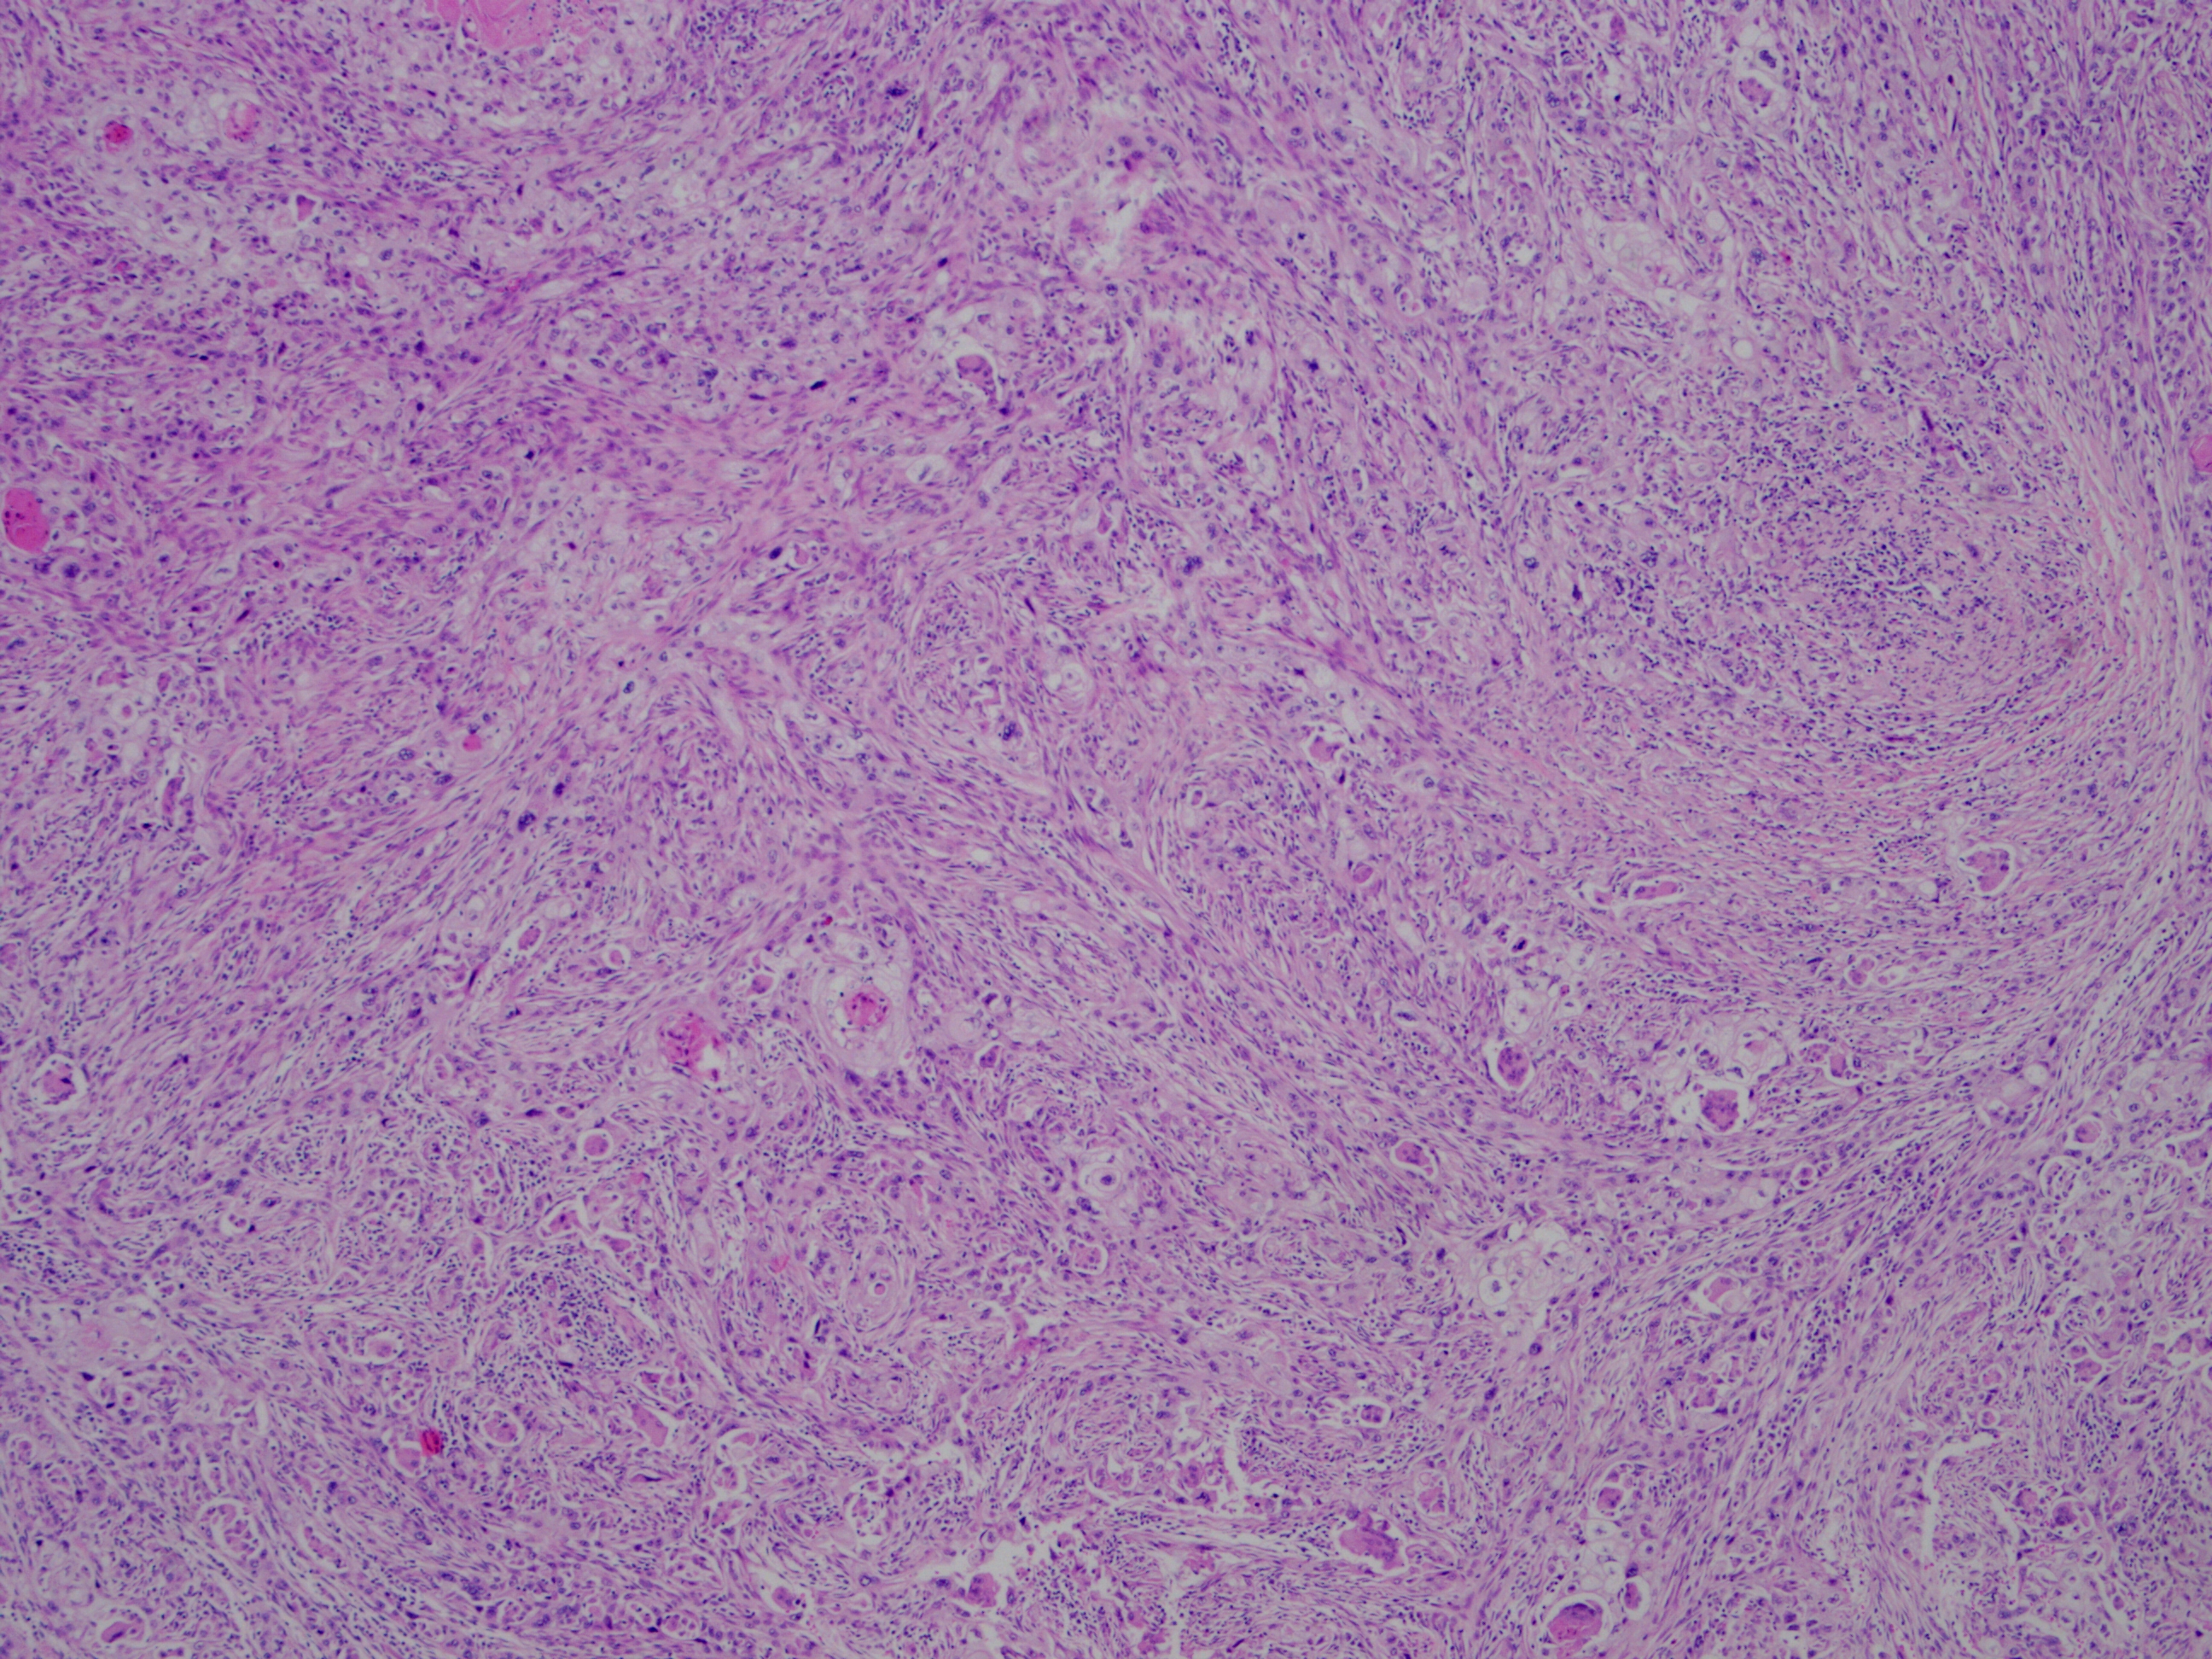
Image 1: H&E stain, 4x objective.
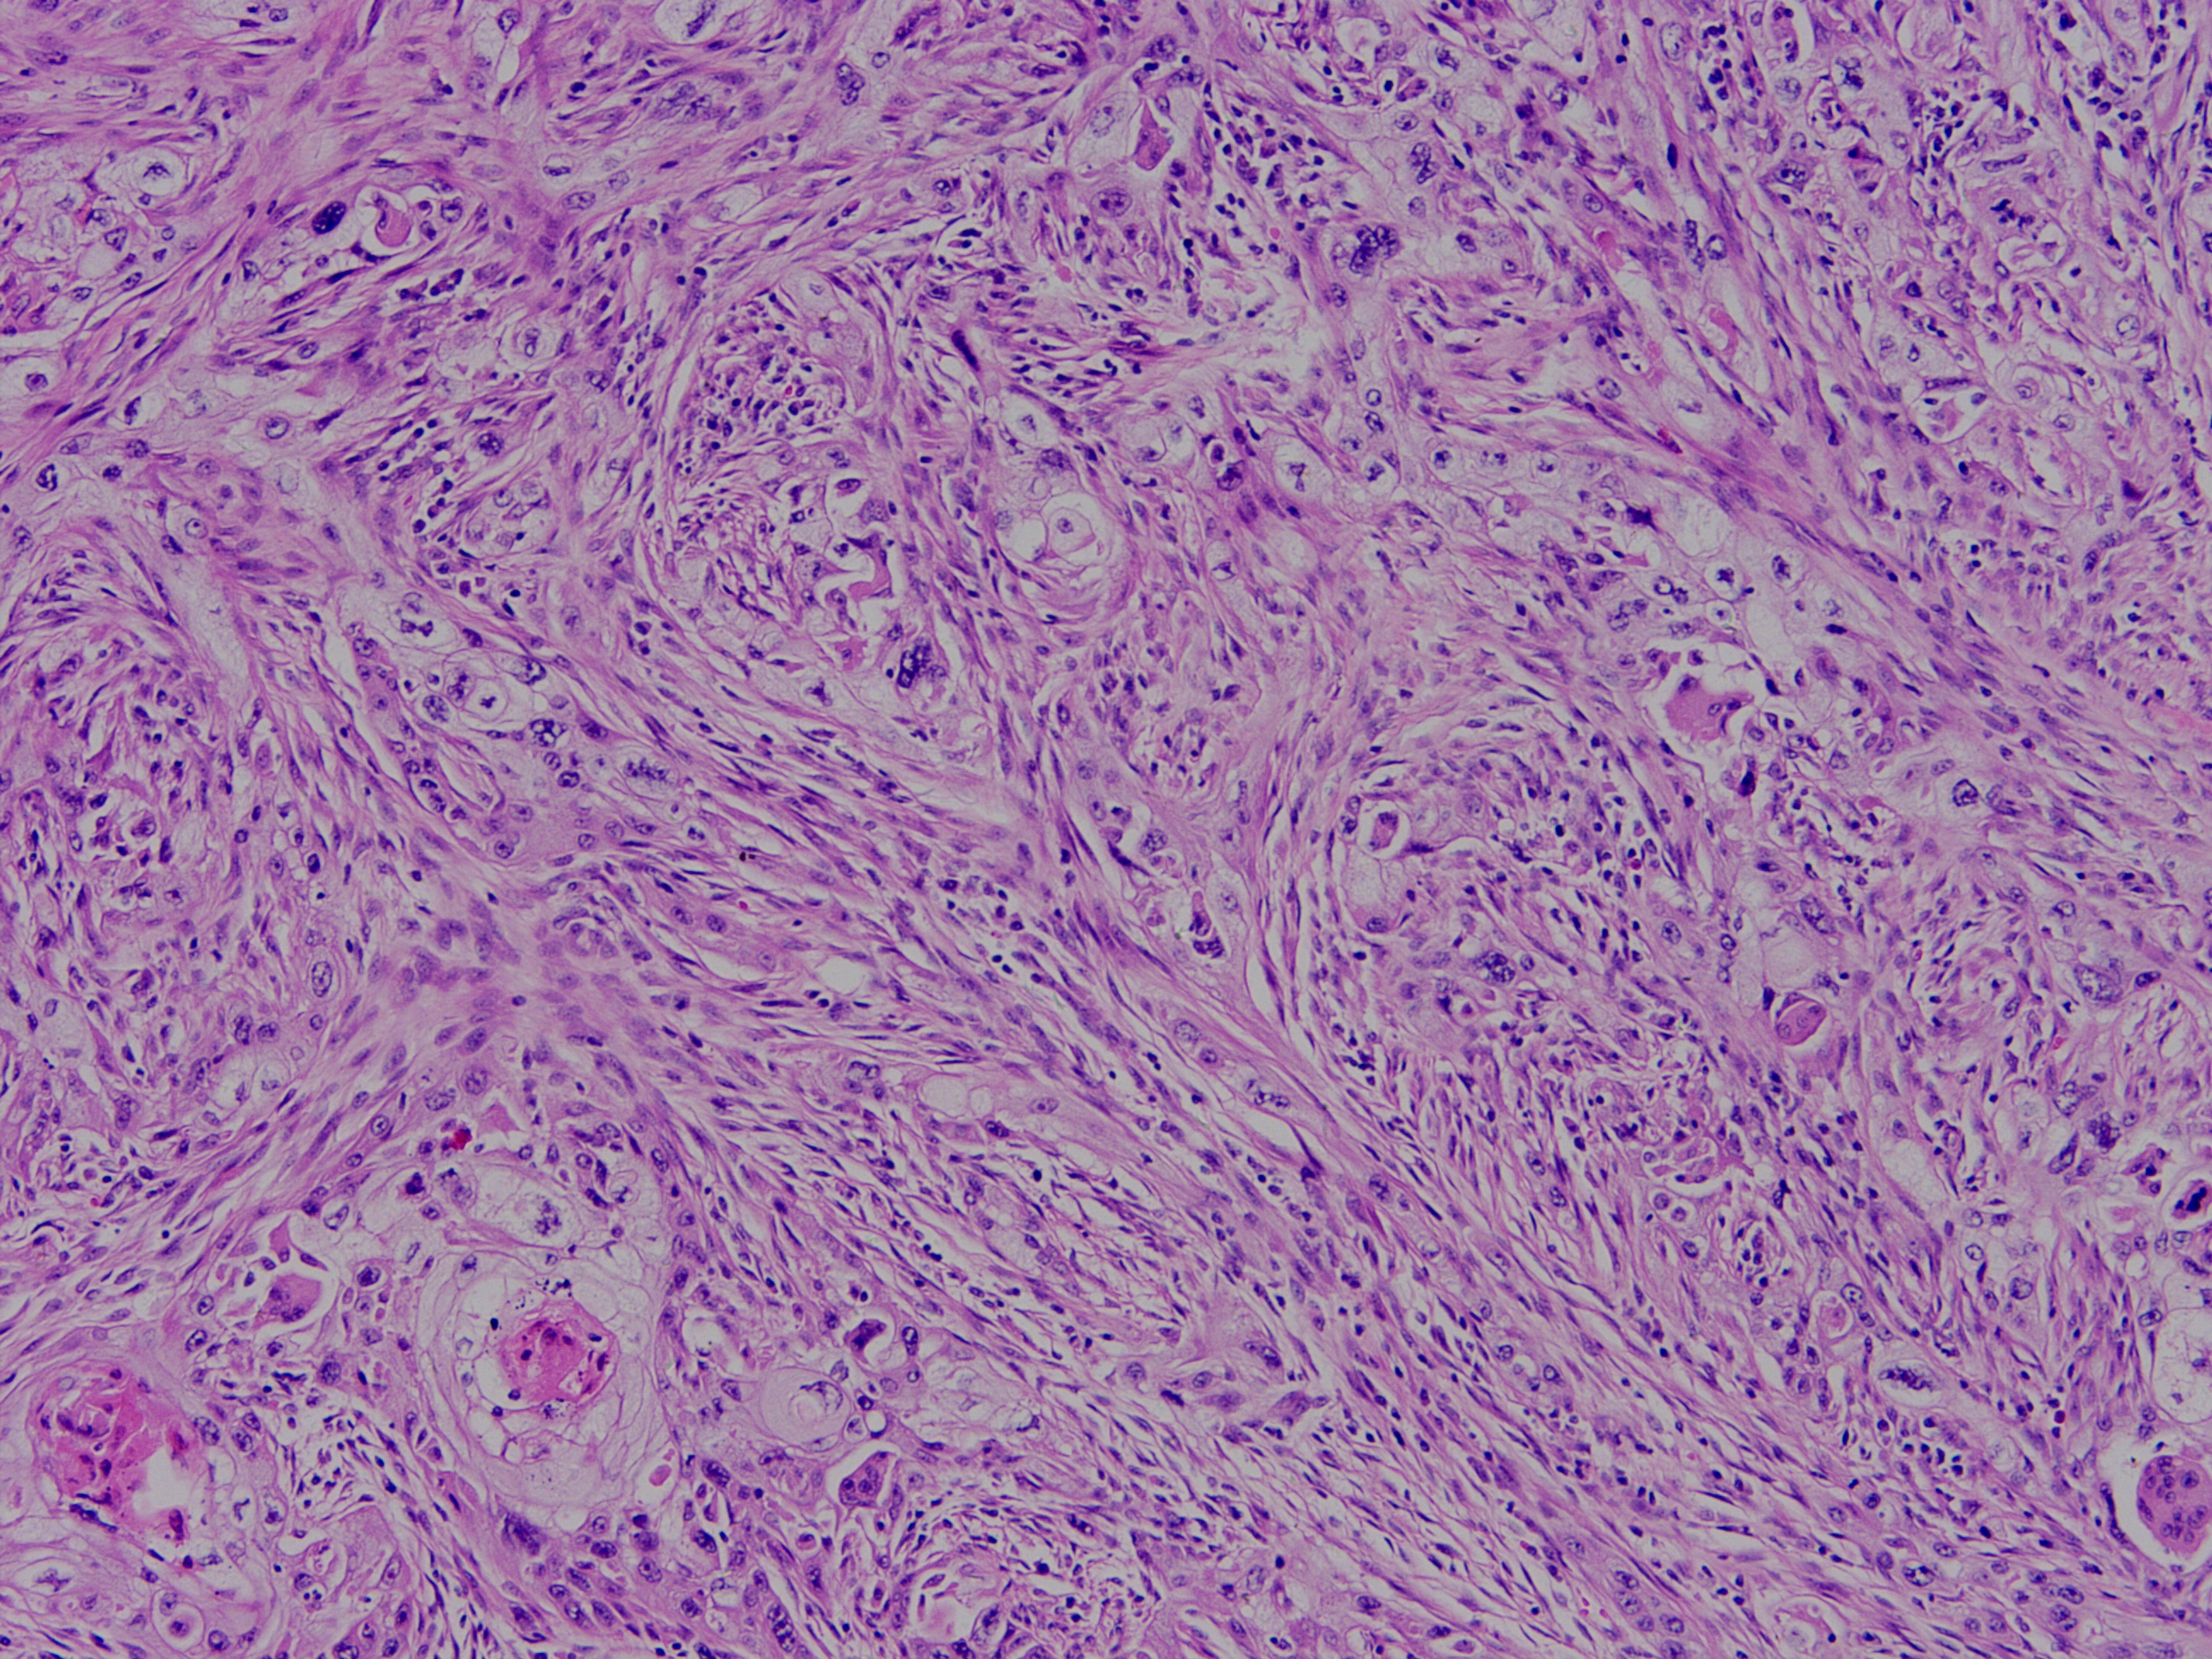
Image 2: H&E stain, 10x objective.
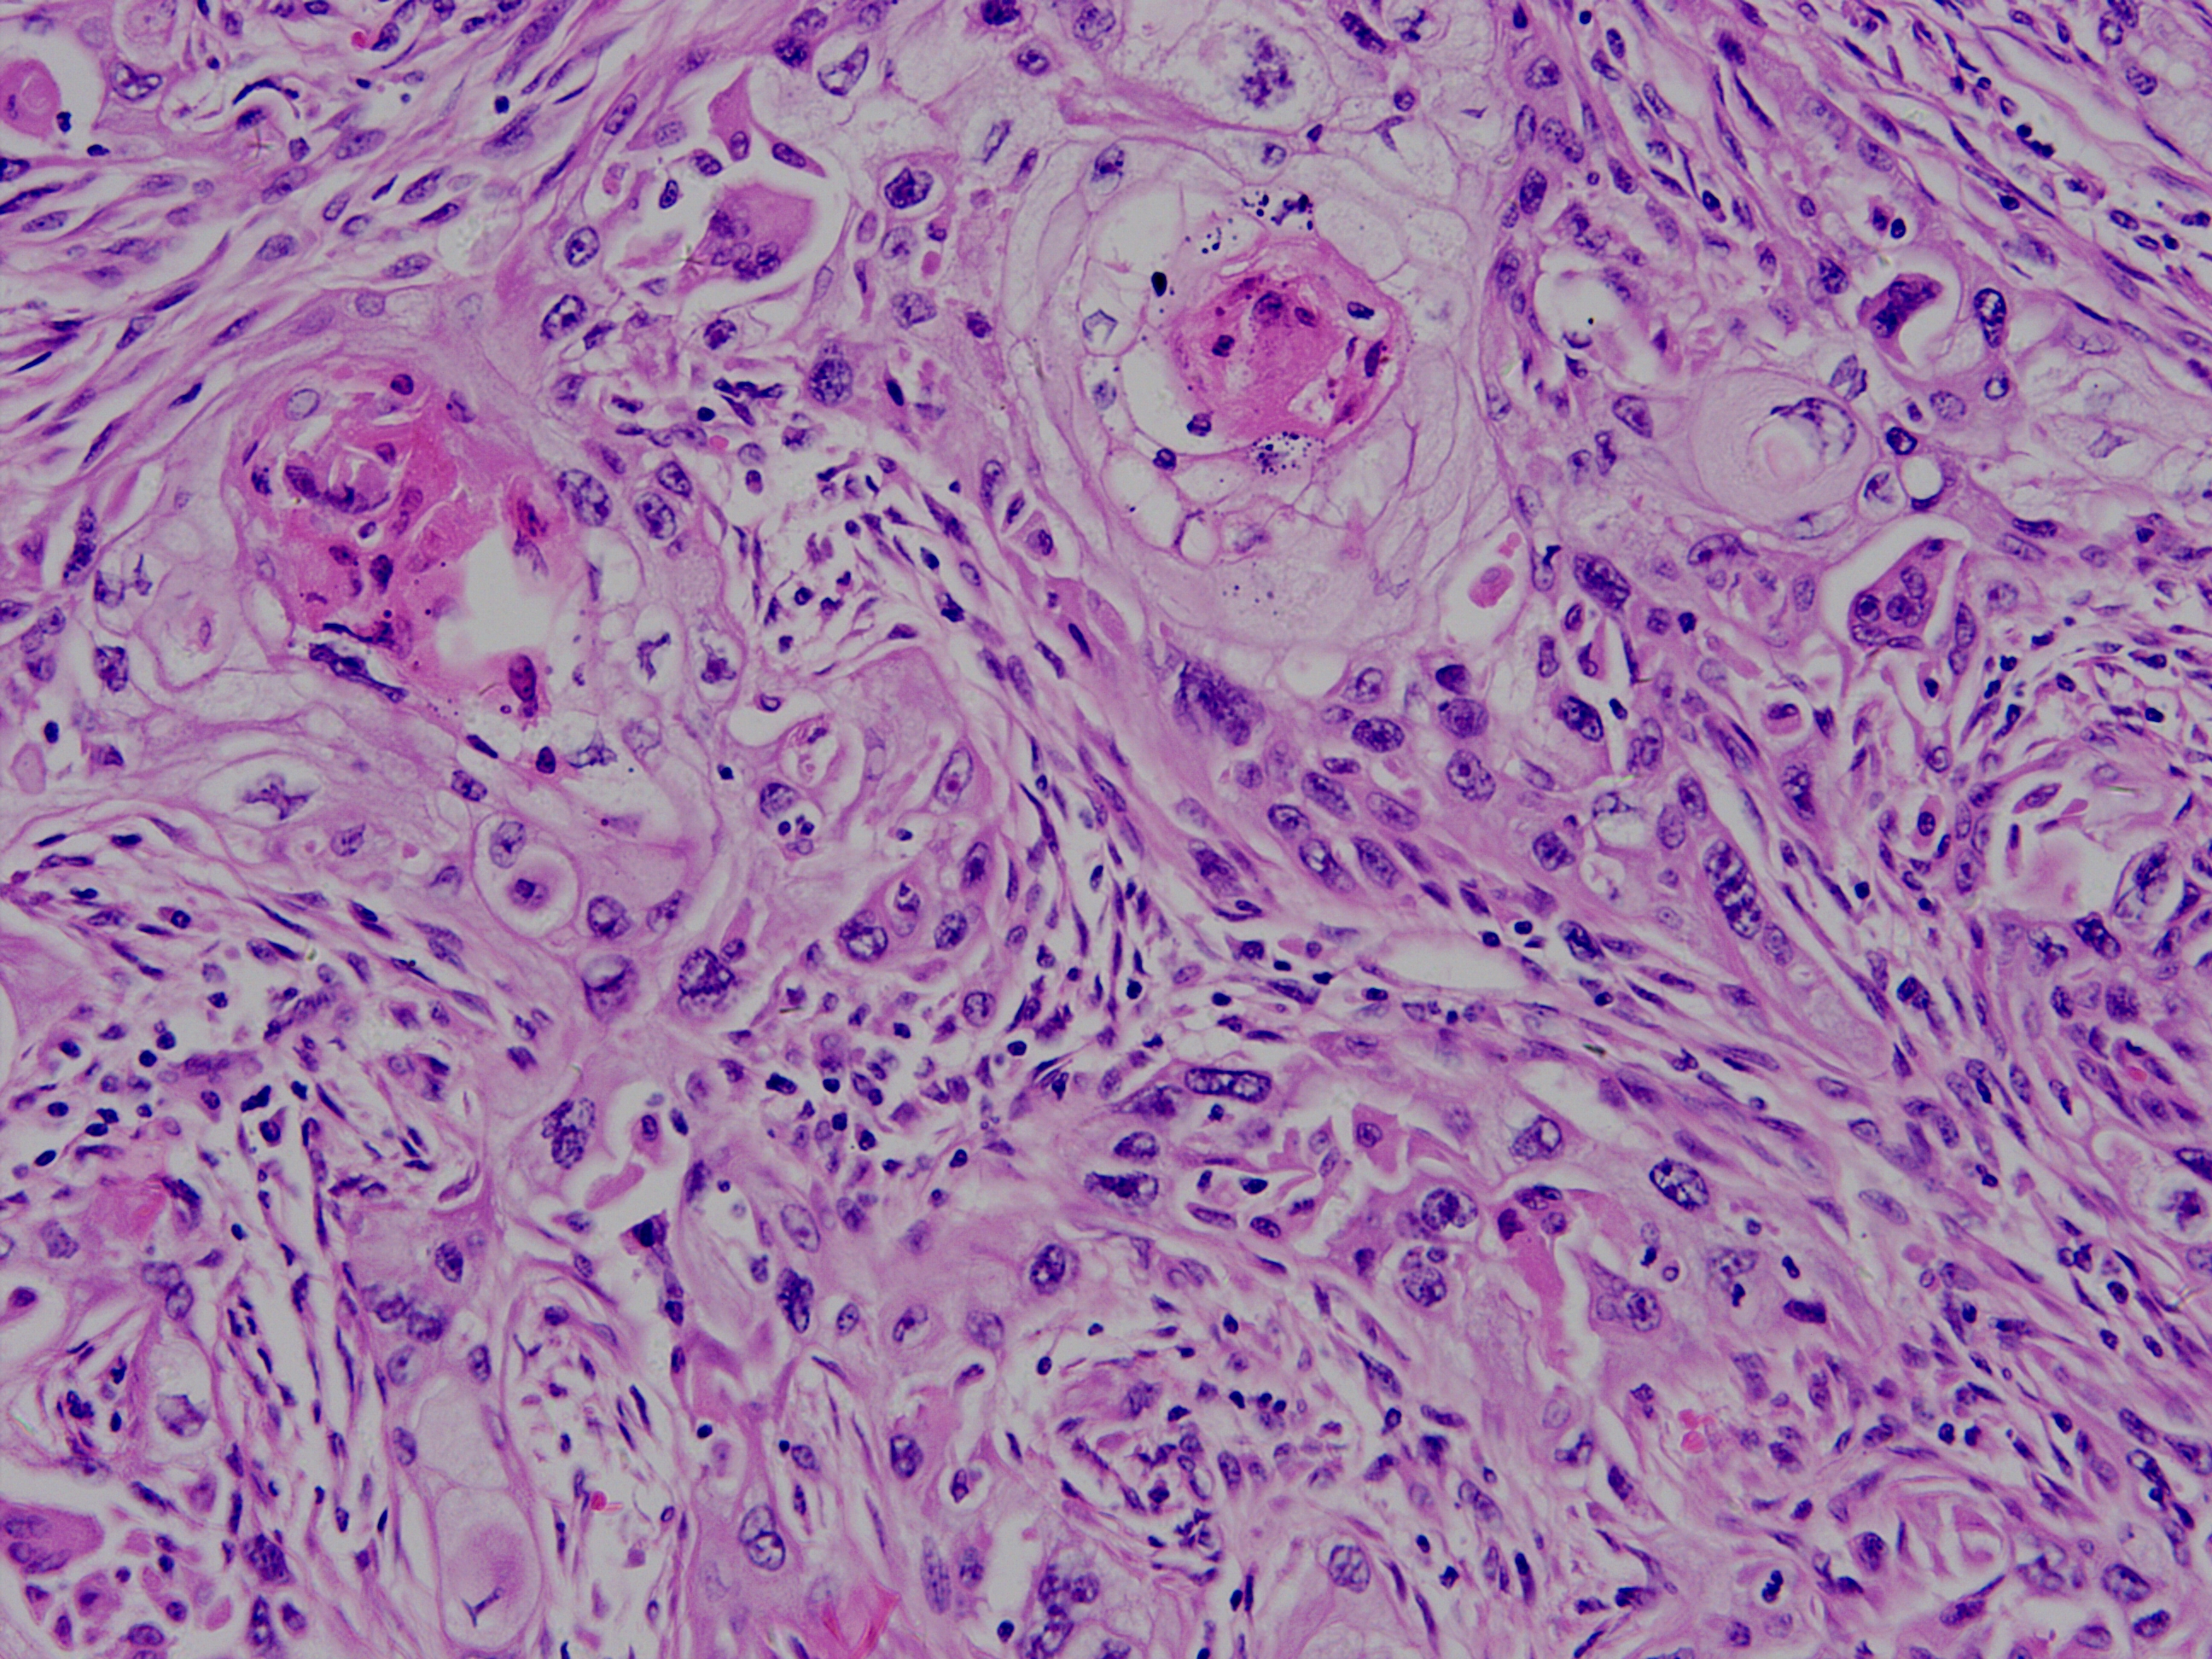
Image 3: H&E stain, 20x objective.
H&E-stained tissue from a patient who had surgery for a lesion of the tongue. The photos show the core of the tumor.
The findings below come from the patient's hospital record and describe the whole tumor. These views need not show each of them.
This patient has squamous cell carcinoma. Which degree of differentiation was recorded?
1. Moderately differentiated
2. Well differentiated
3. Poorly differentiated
Answer: 3. Poorly differentiated.
The patient's record lists perineural invasion and regional lymph node metastasis. There is no record of vascular invasion. The resection margin was clear of tumor.